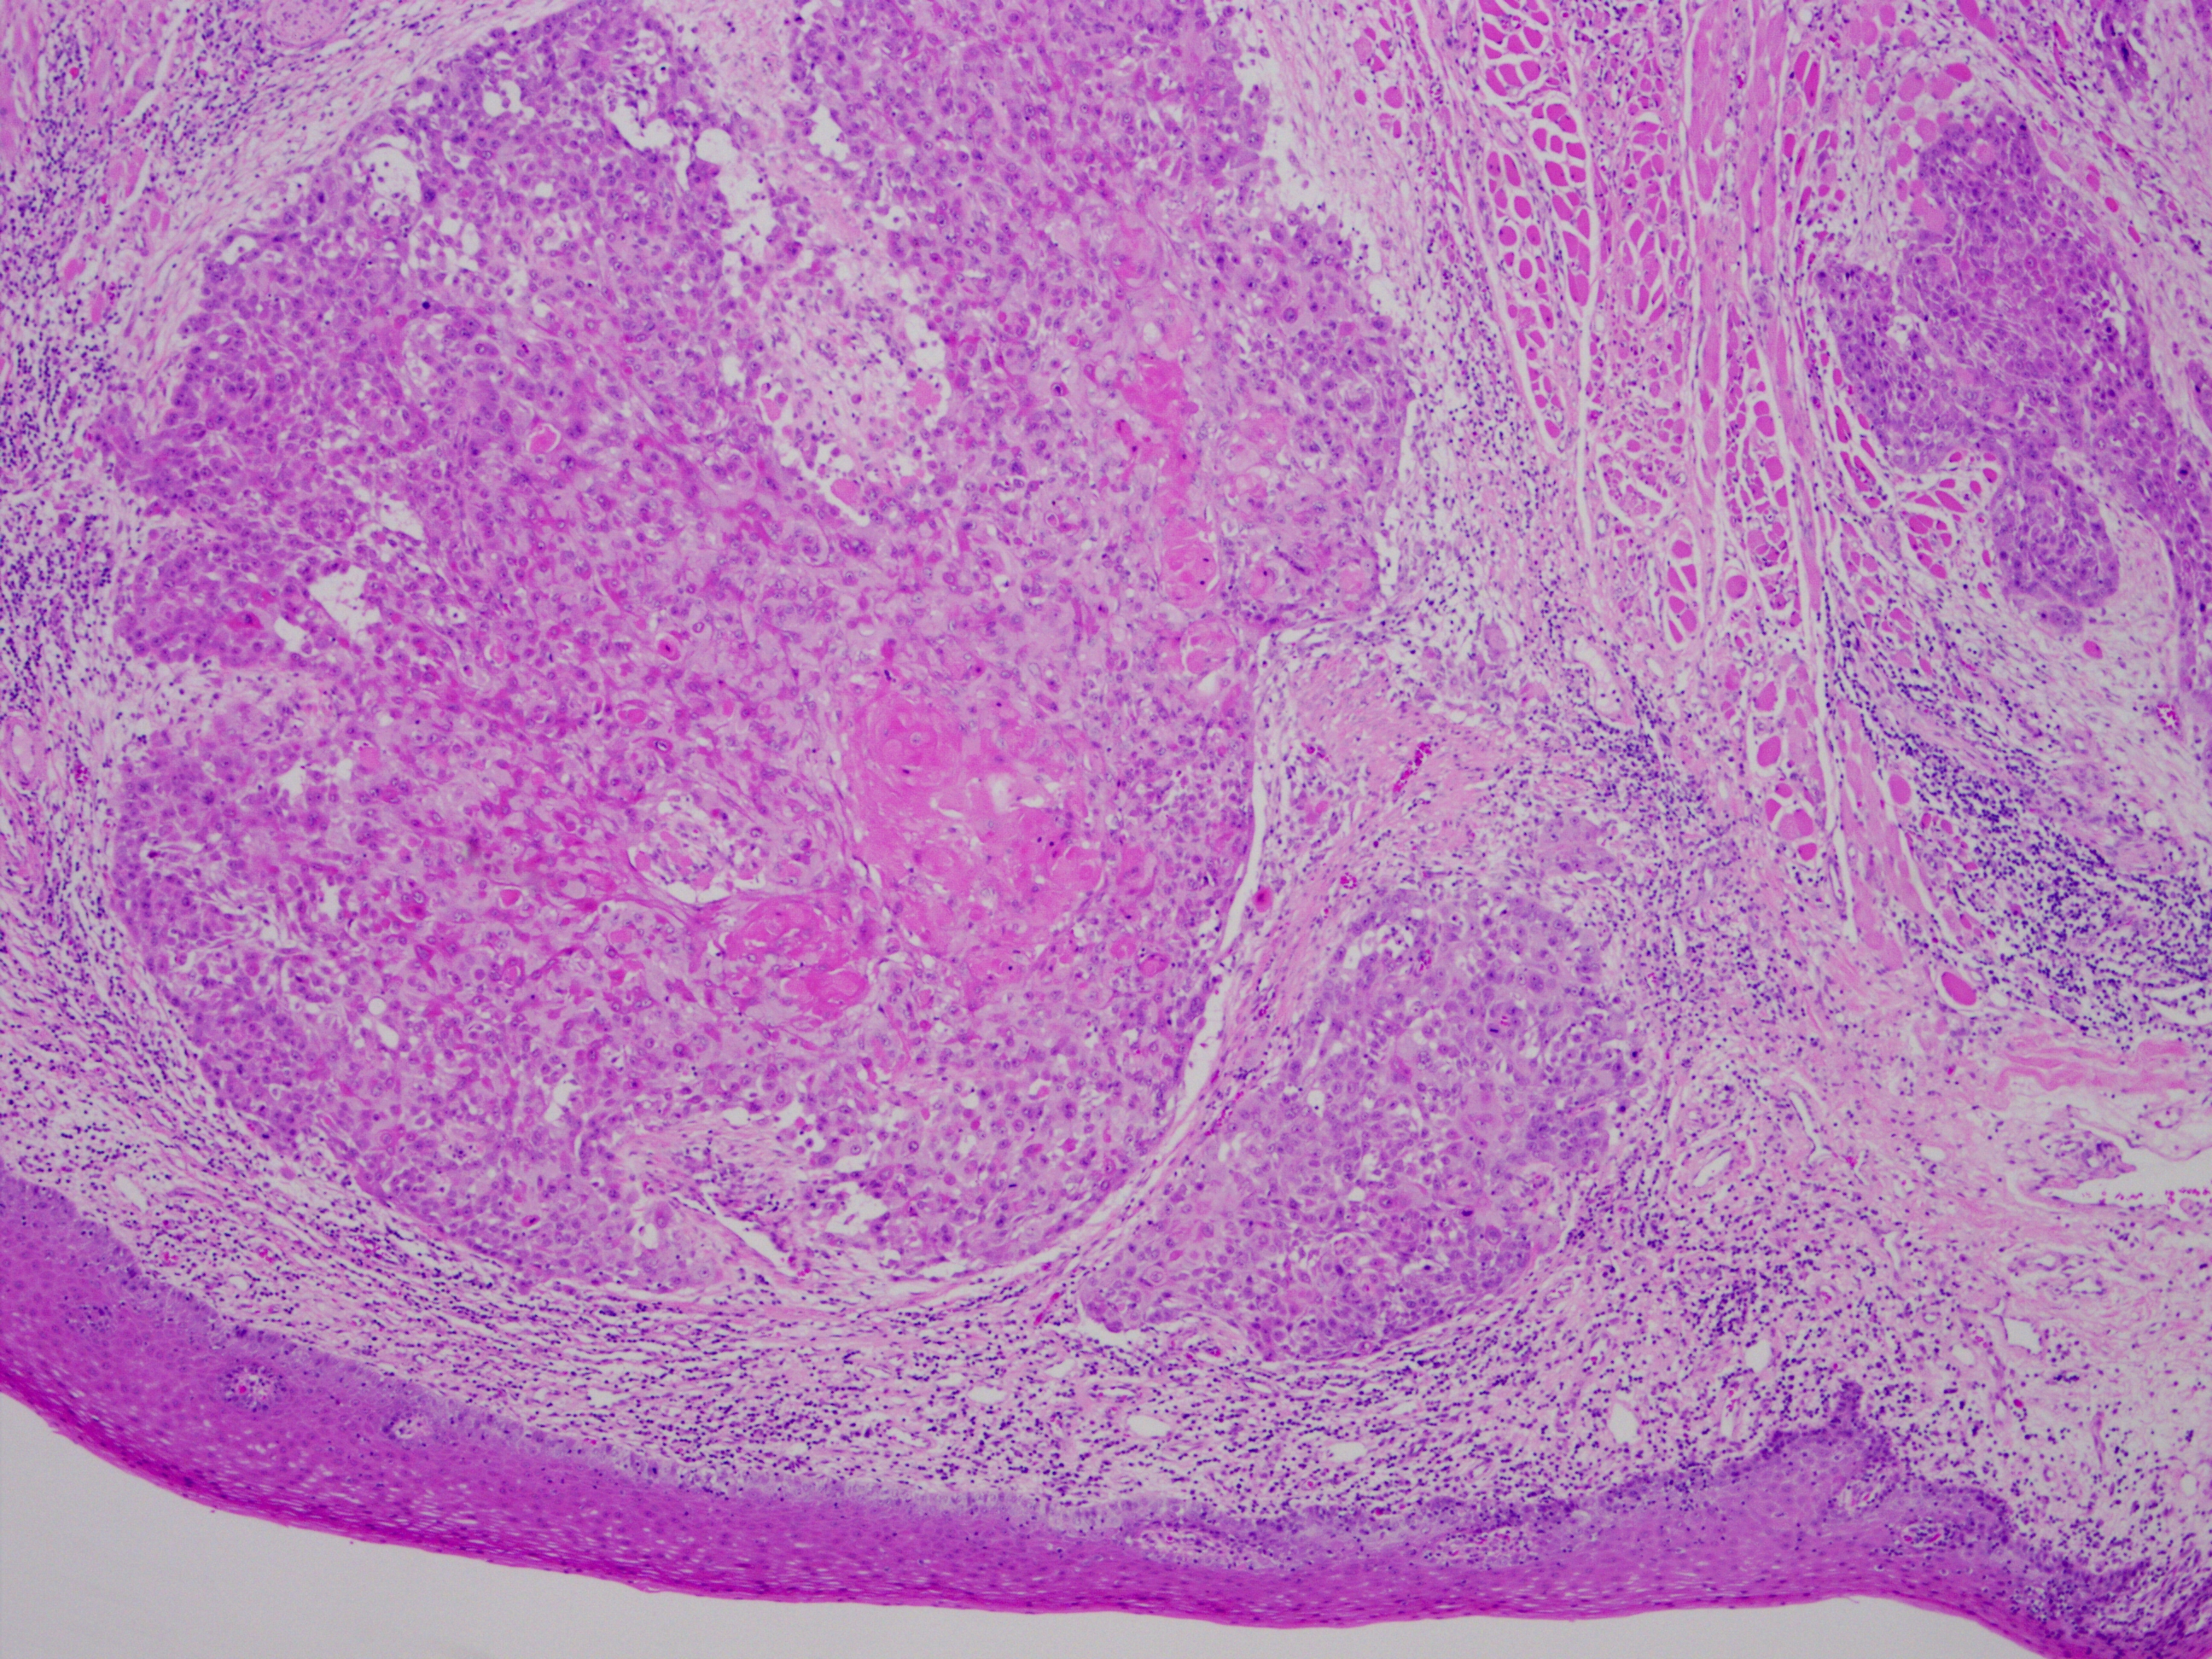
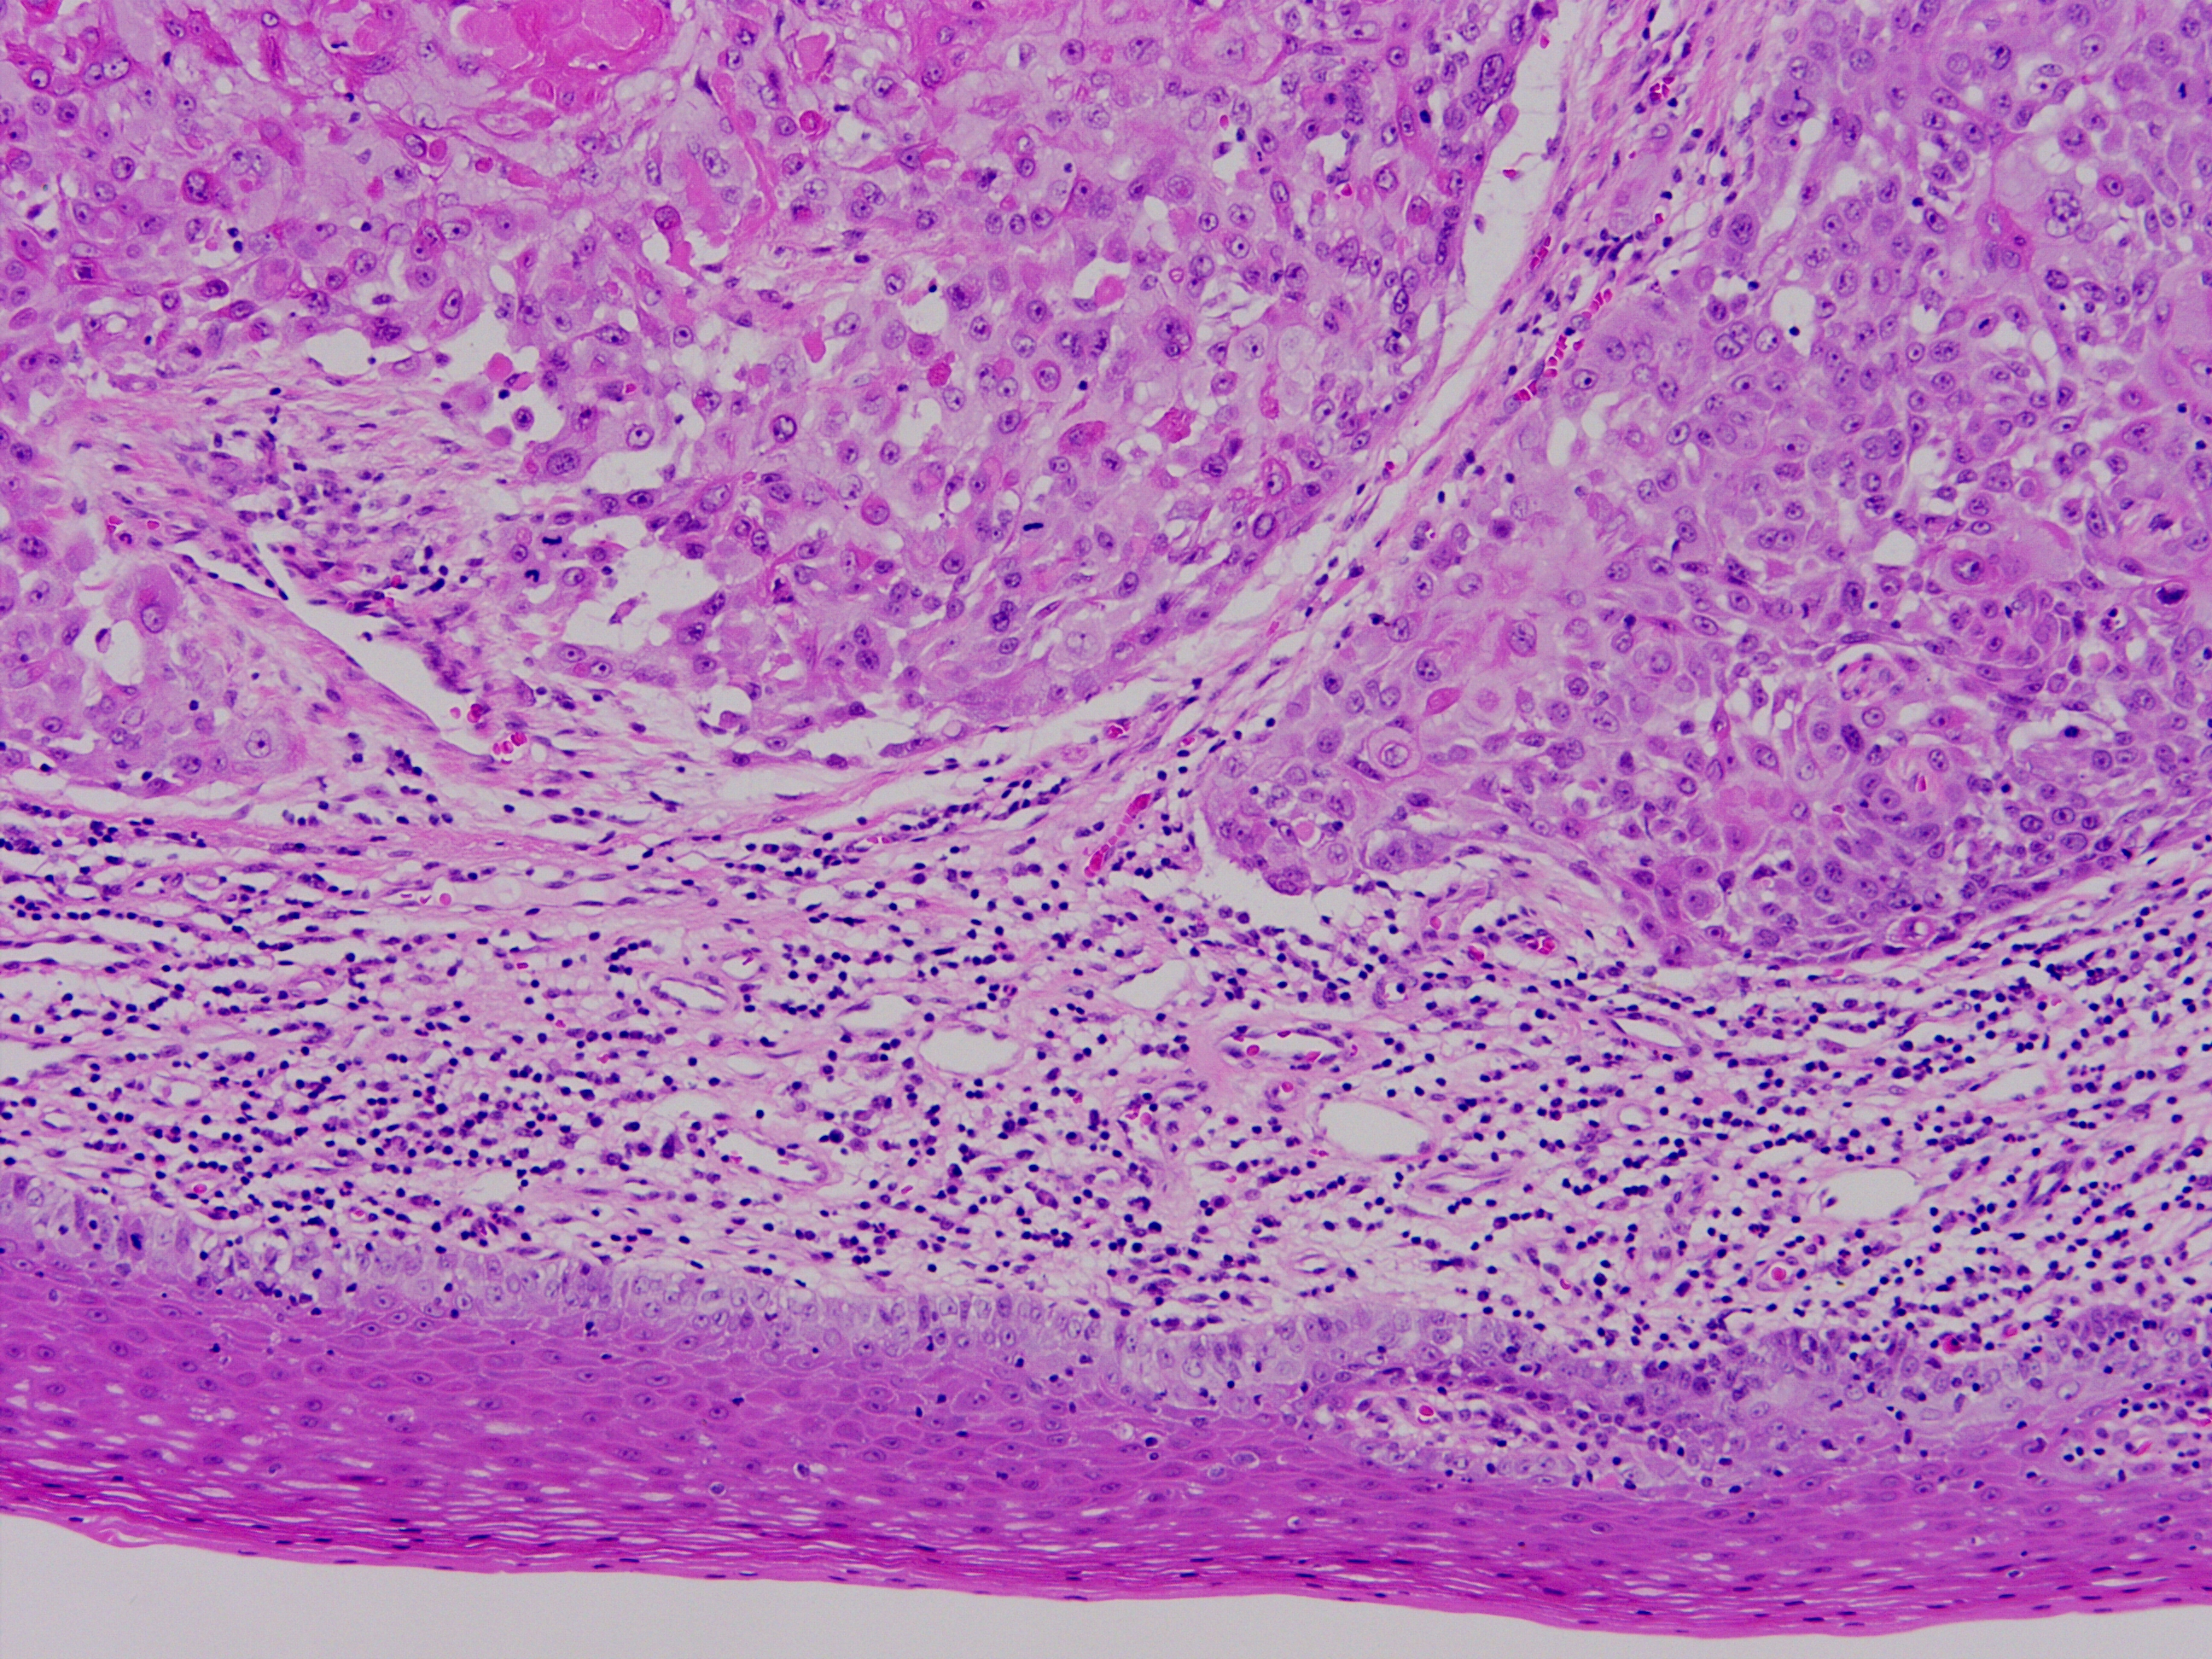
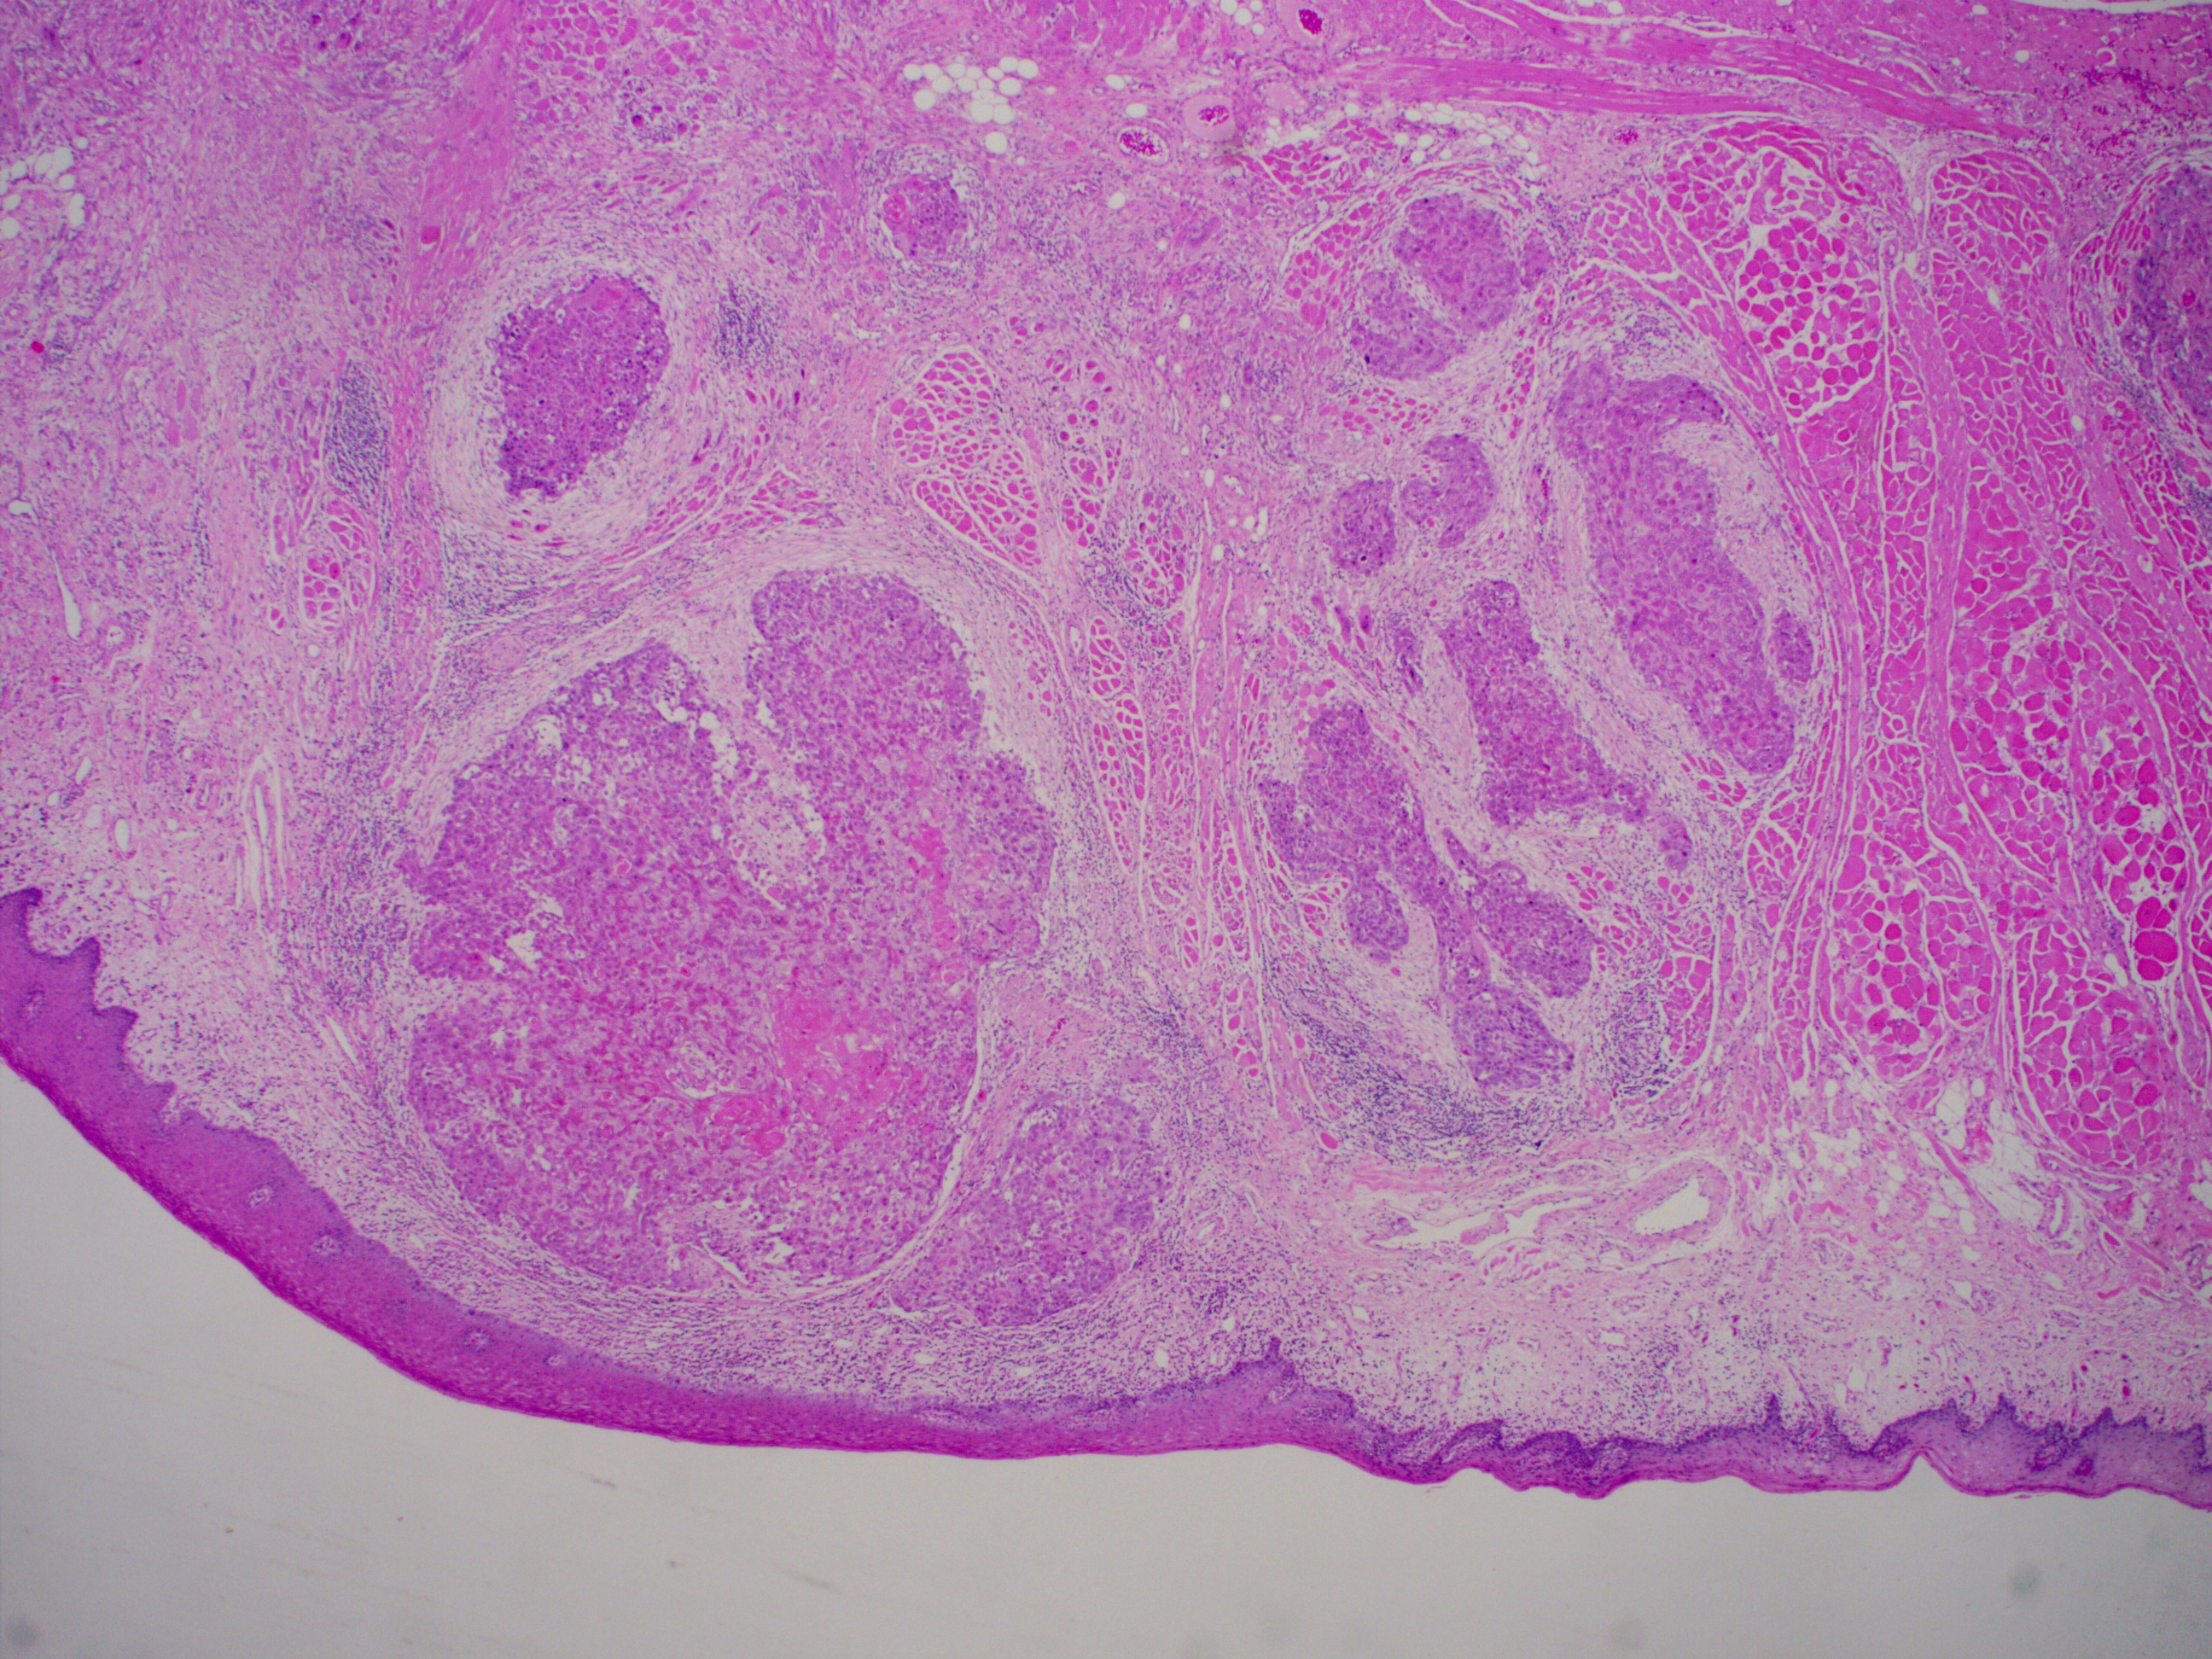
H&E section from the tongue showing the tumor at ×40, ×100 and ×20, in that order.
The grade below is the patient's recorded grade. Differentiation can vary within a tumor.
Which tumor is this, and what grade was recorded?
Squamous cell carcinoma, moderately differentiated.